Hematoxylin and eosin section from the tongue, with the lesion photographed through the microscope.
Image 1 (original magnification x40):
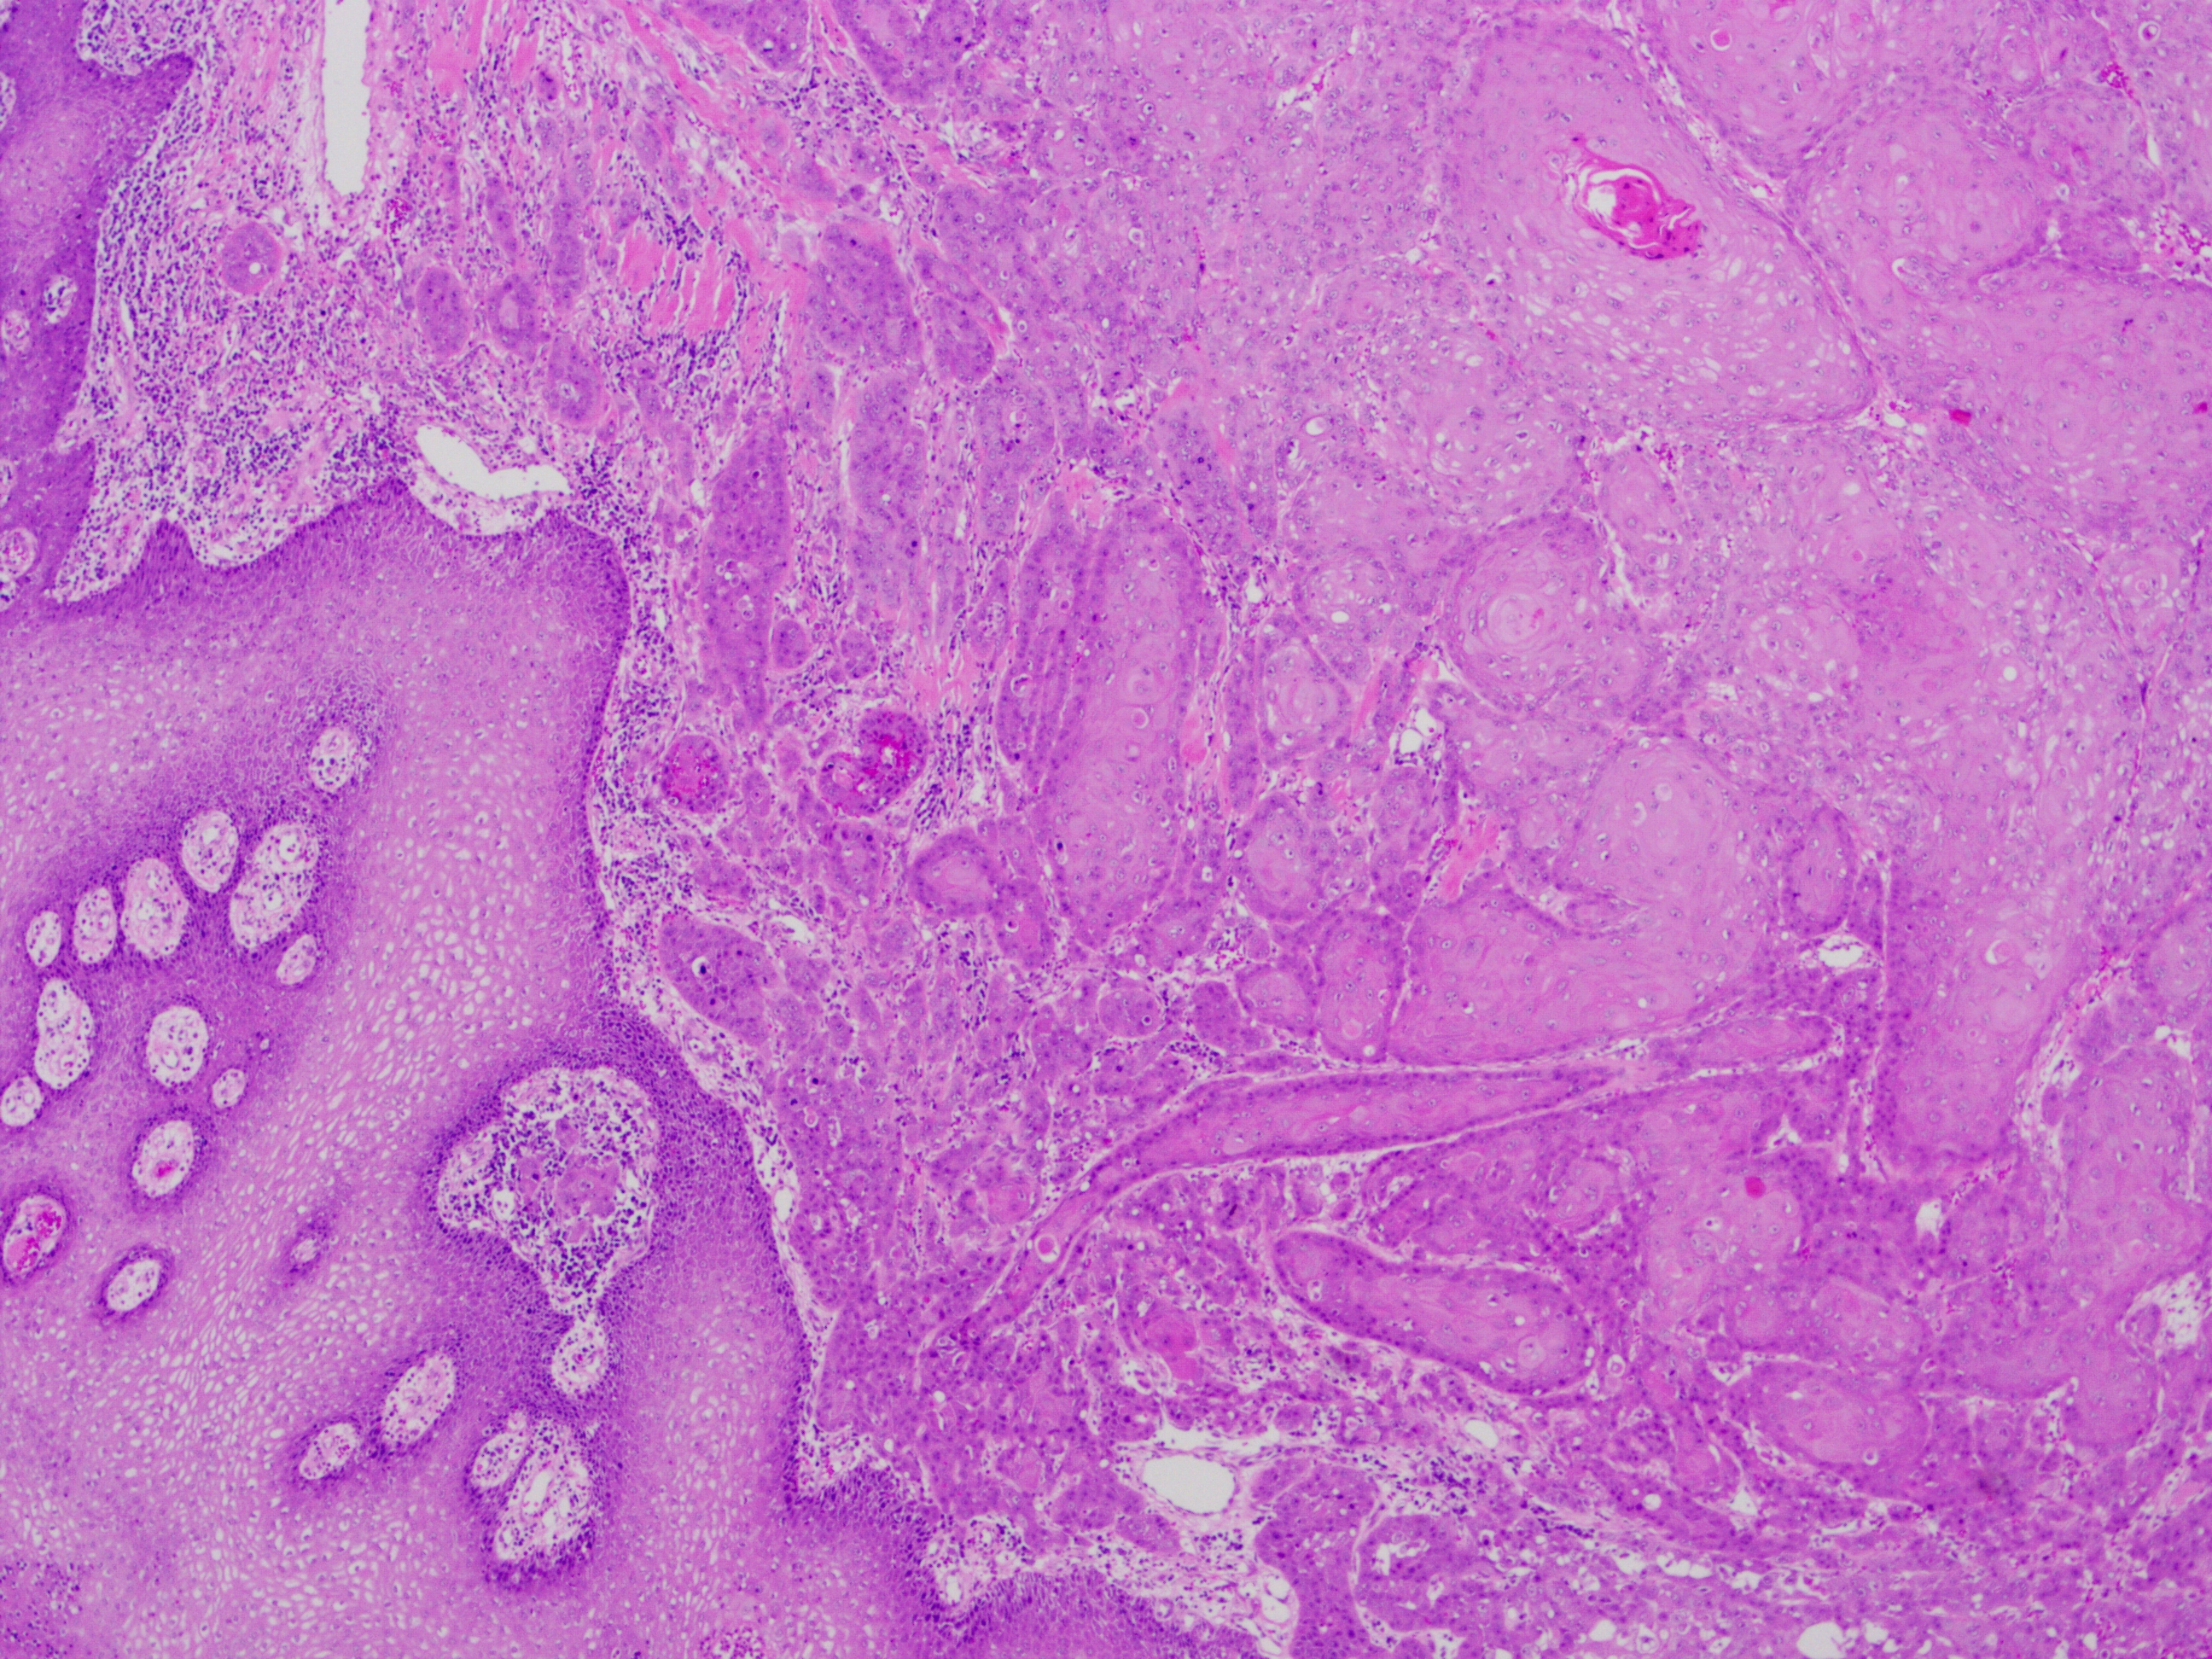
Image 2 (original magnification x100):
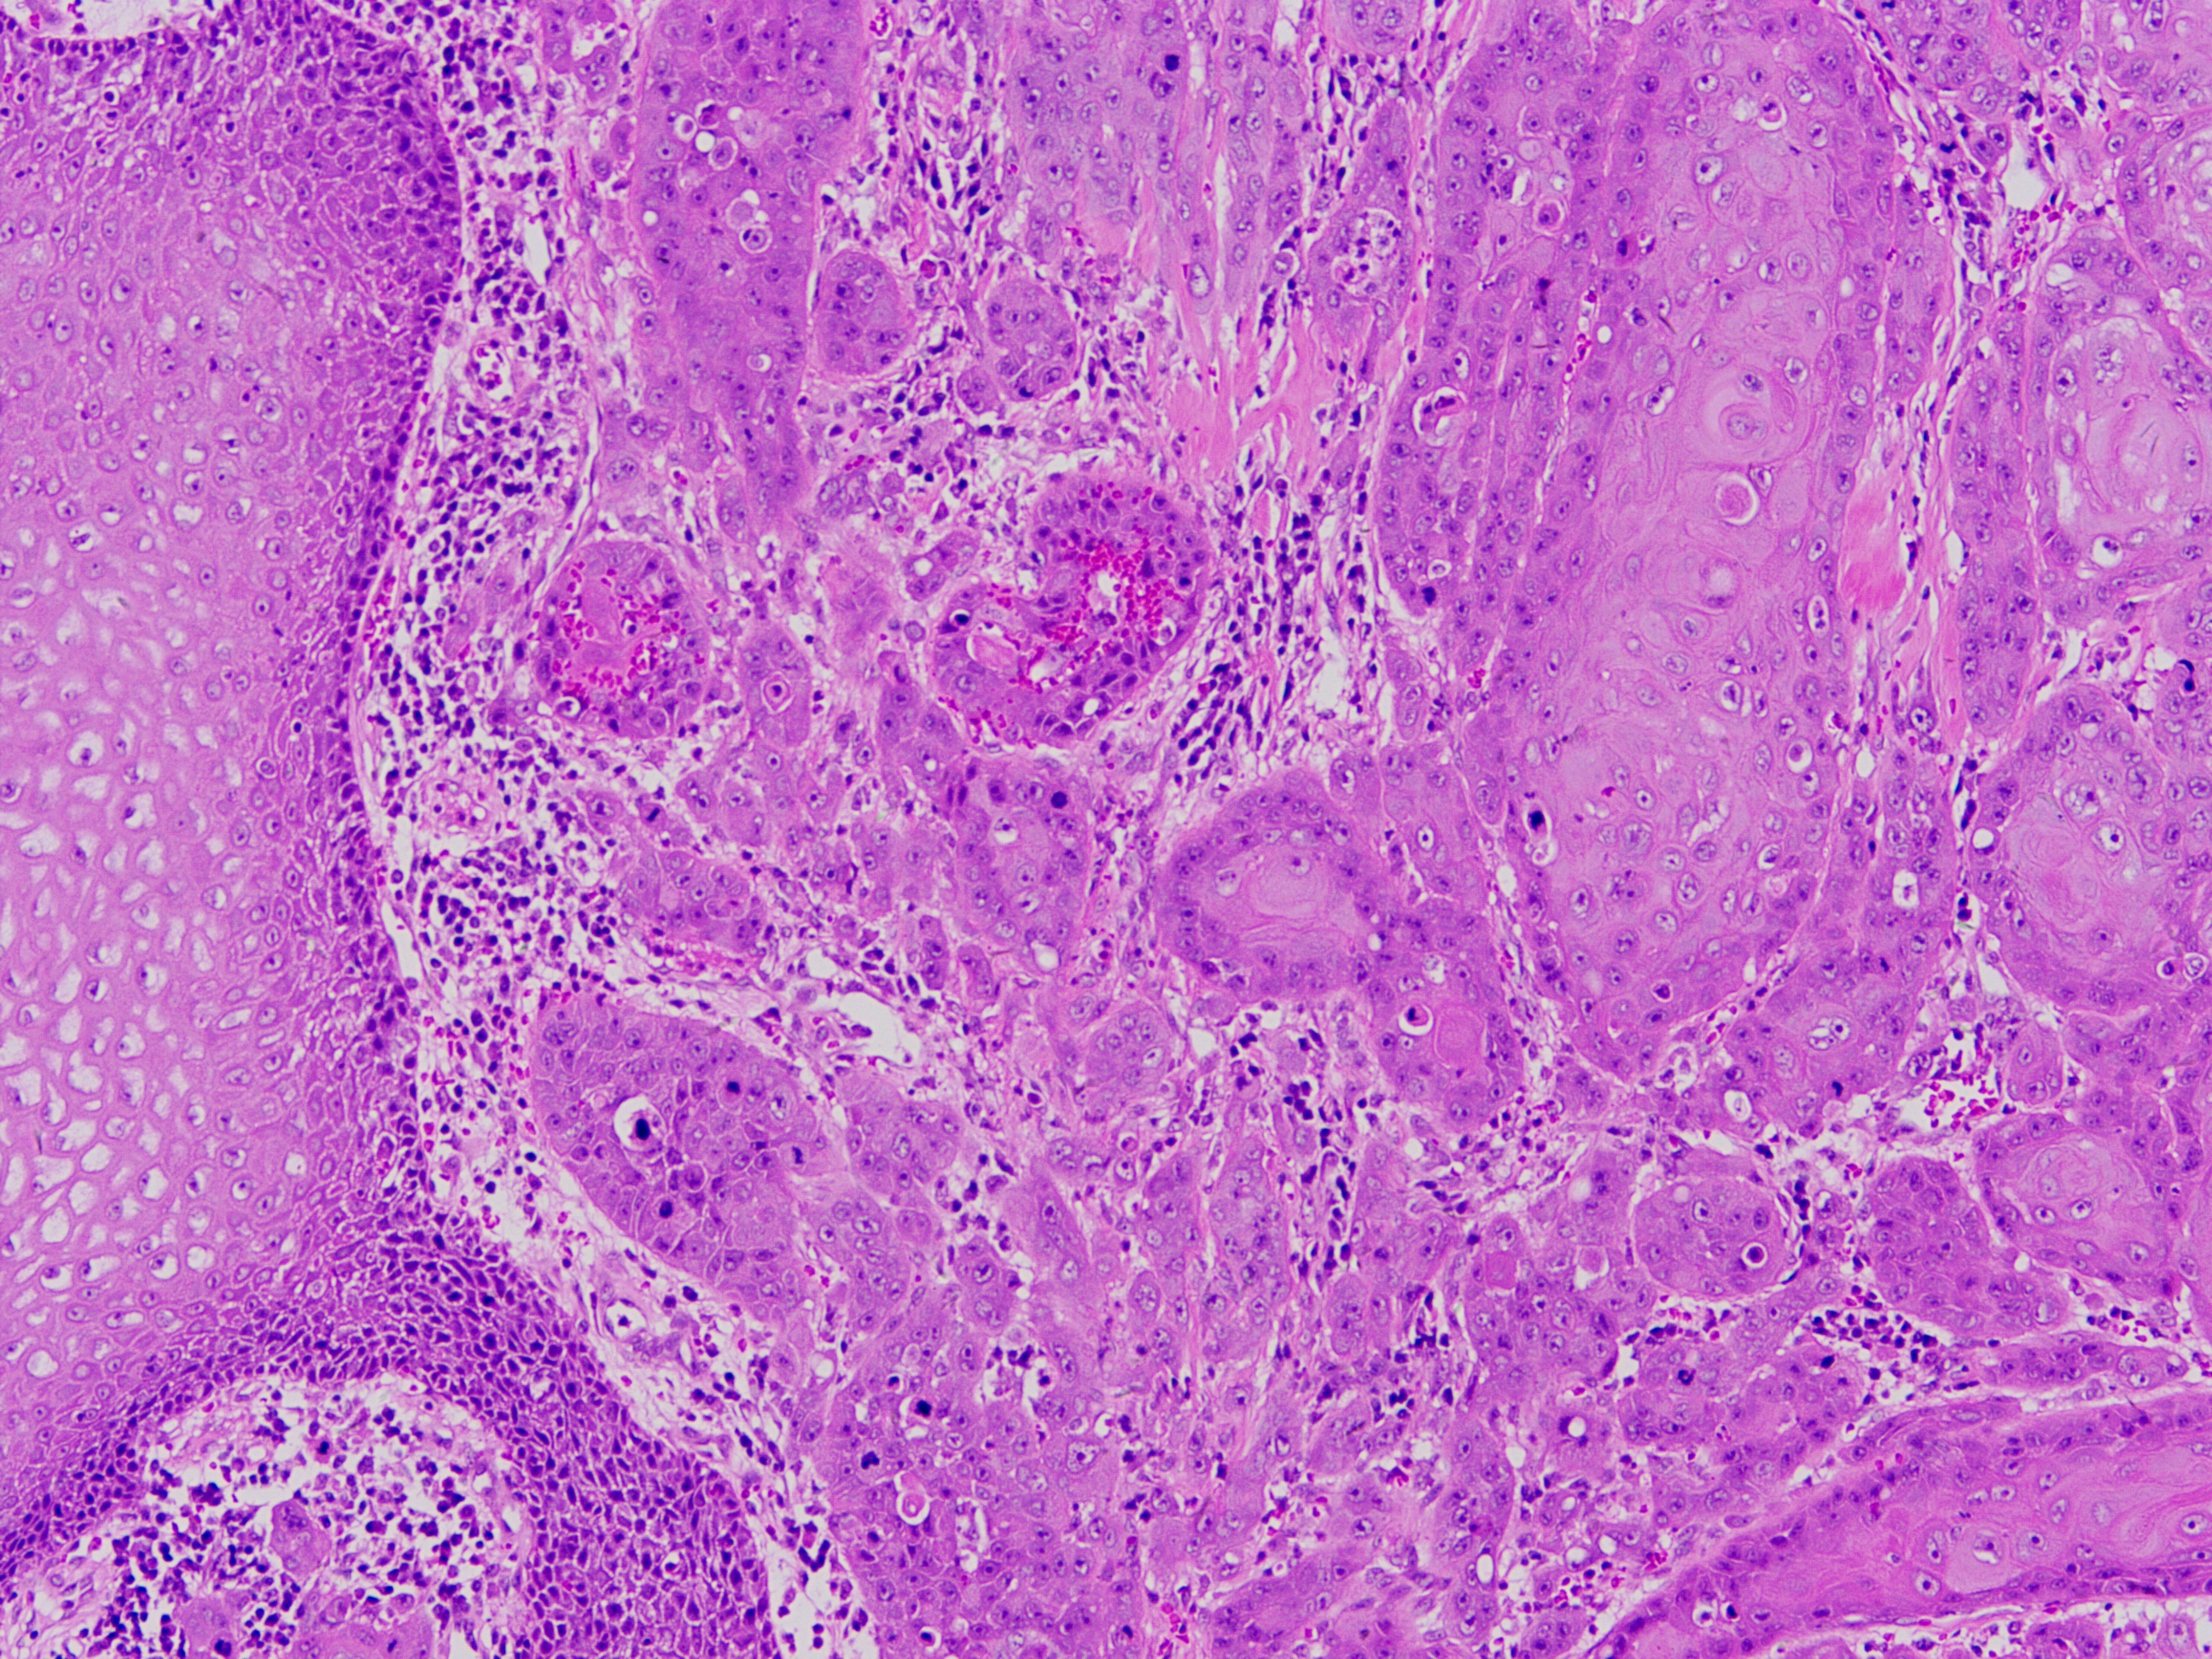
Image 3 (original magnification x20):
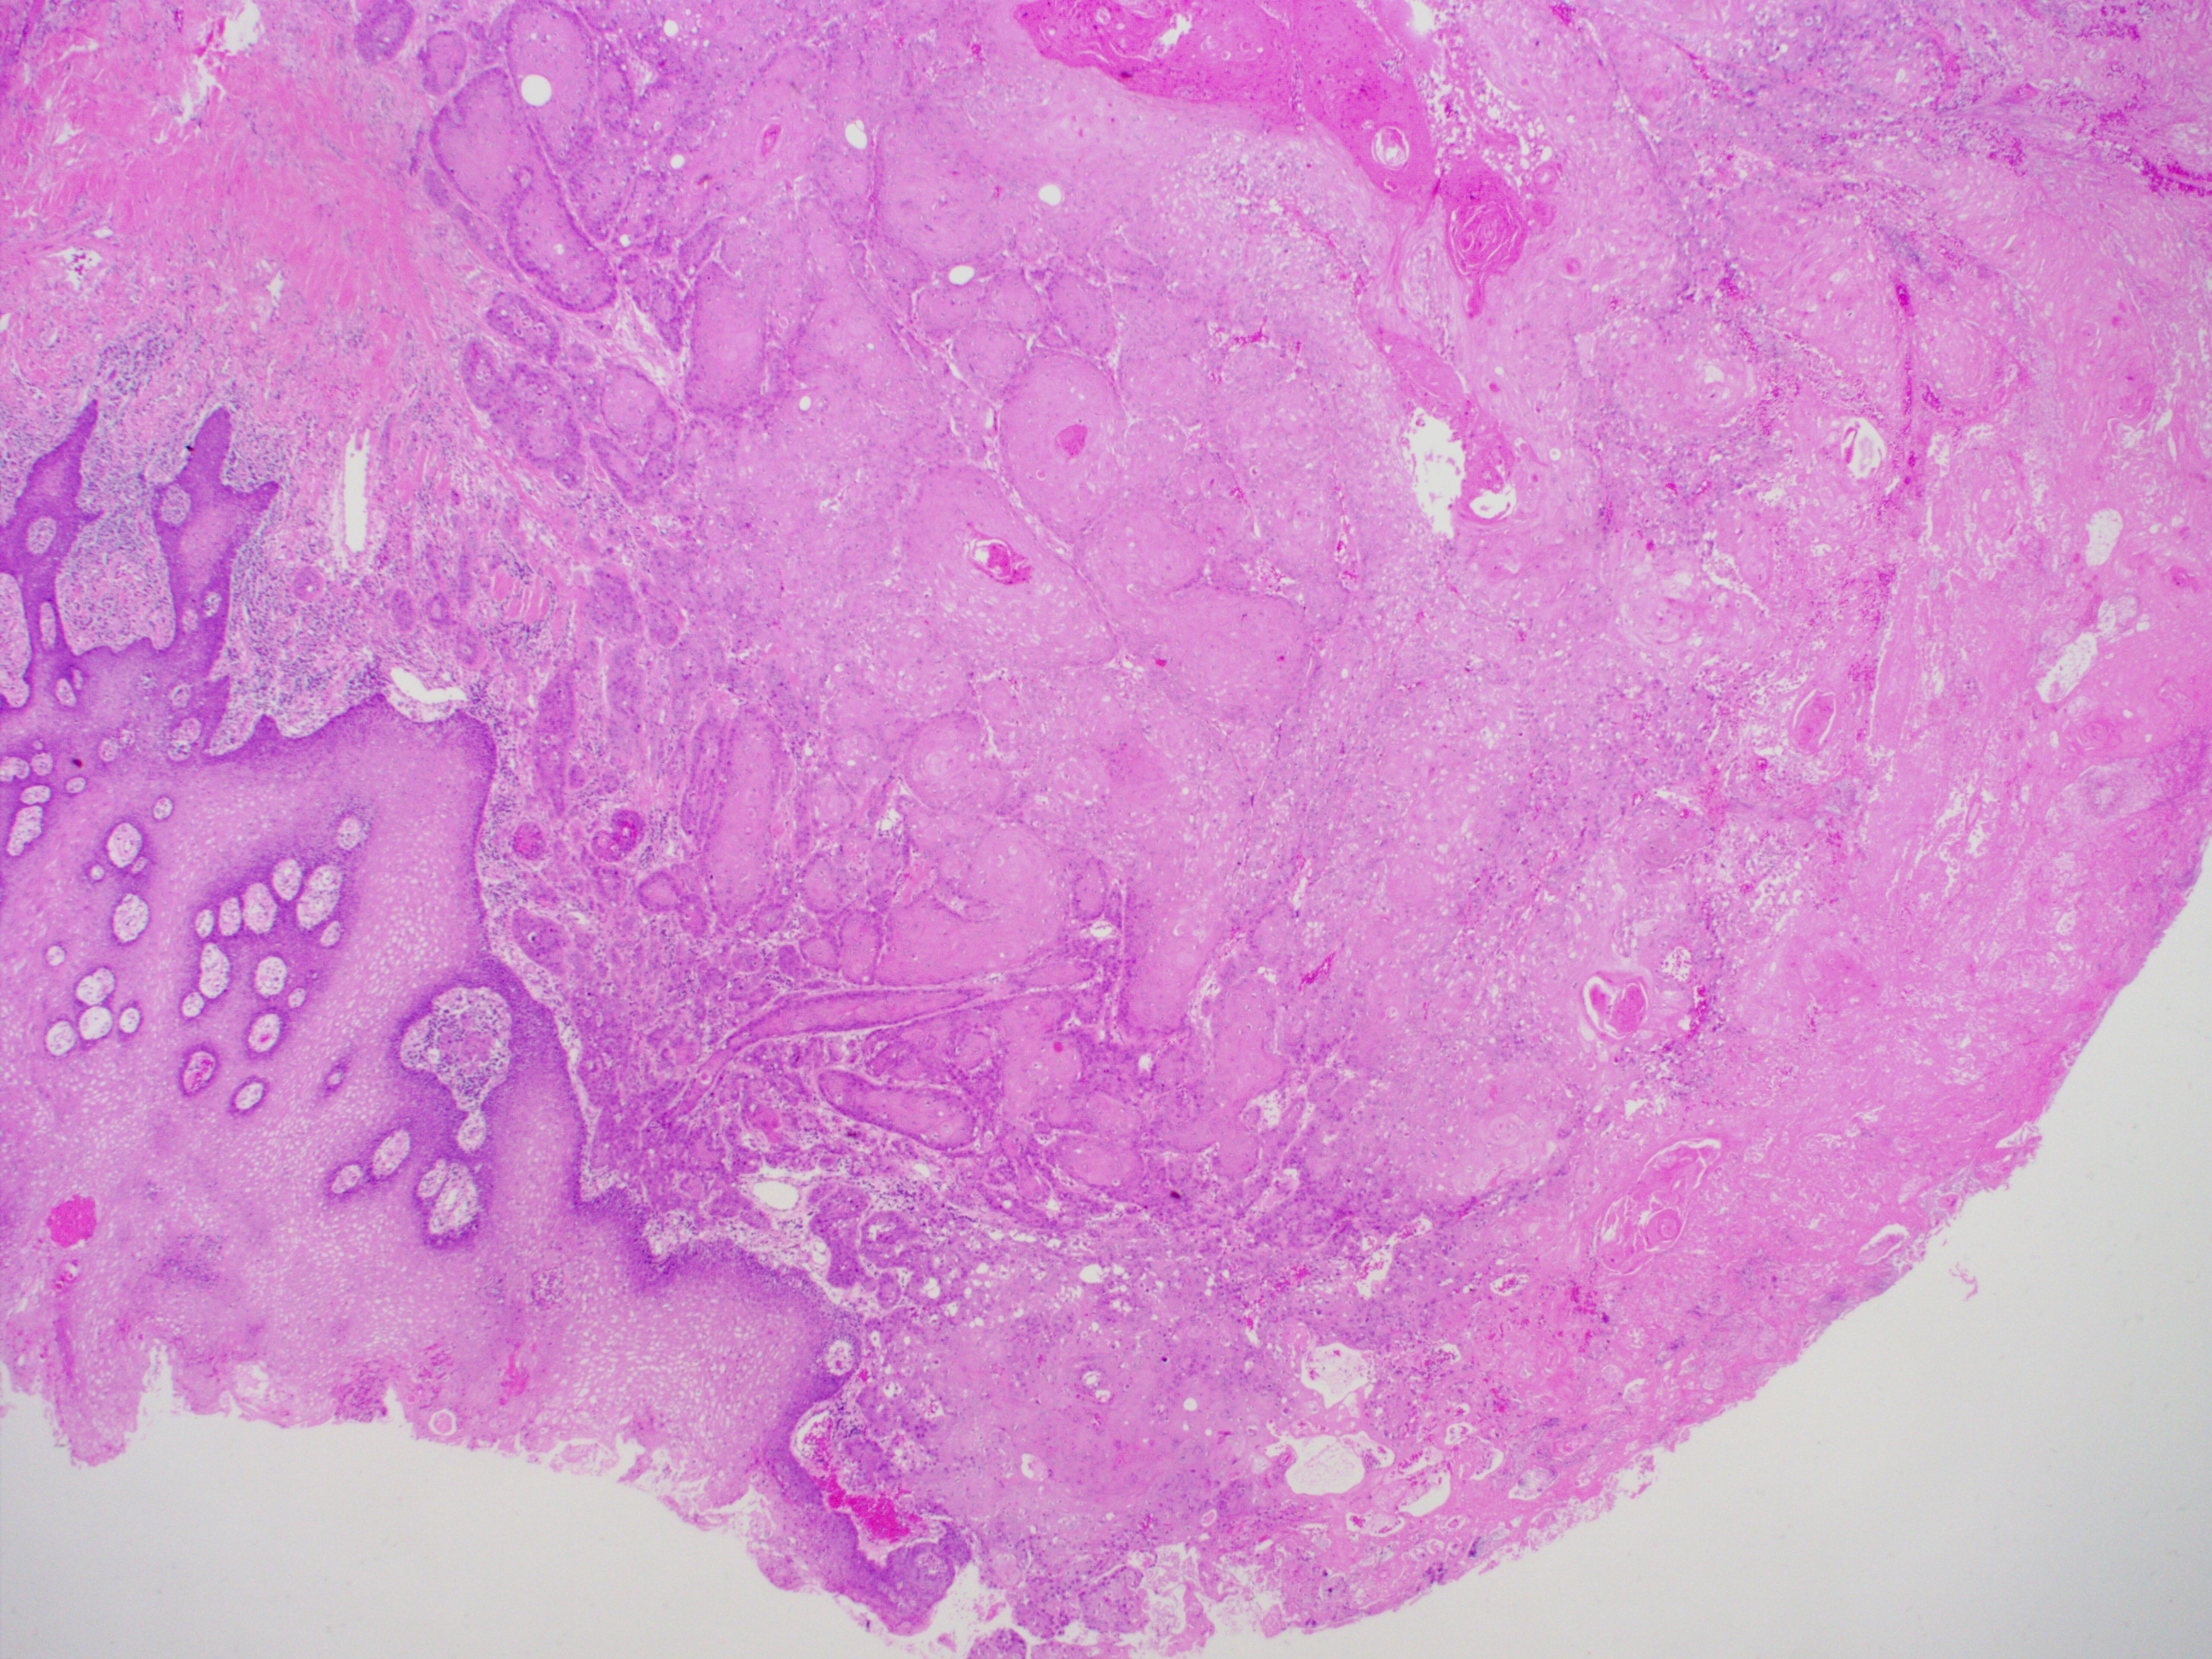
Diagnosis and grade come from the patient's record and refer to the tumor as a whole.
Pathology gave a diagnosis of well differentiated squamous cell carcinoma of the tongue.